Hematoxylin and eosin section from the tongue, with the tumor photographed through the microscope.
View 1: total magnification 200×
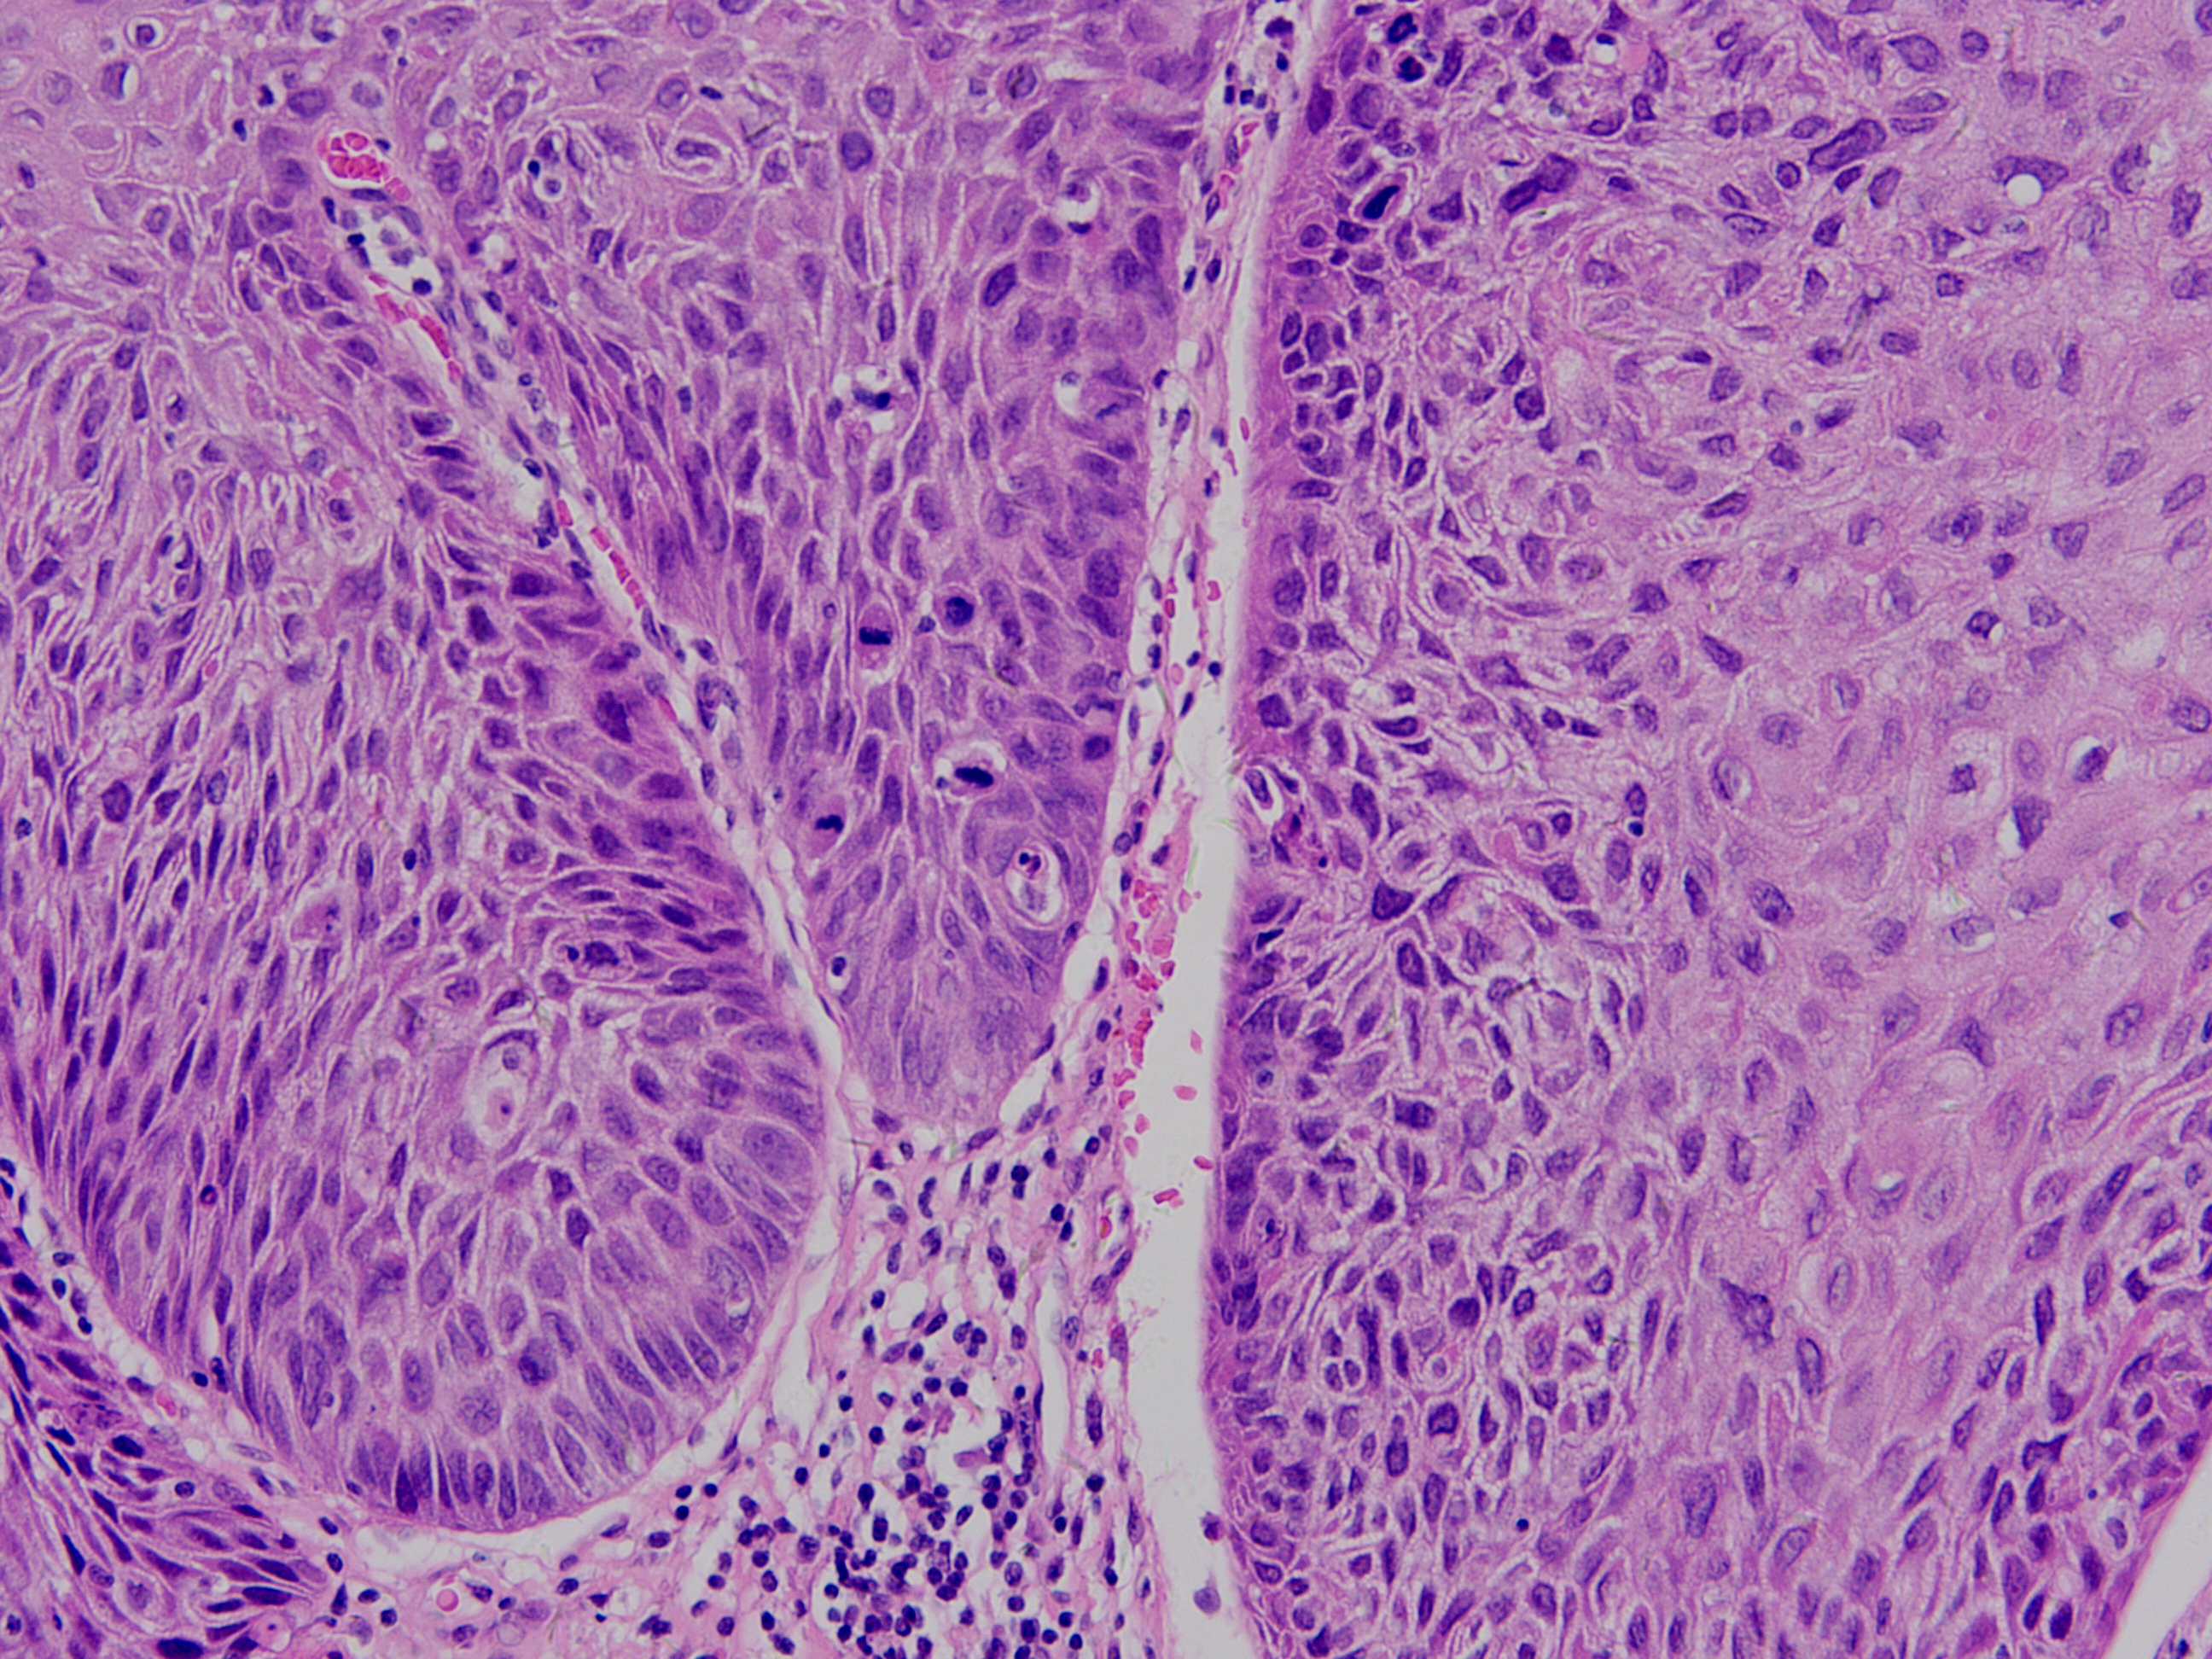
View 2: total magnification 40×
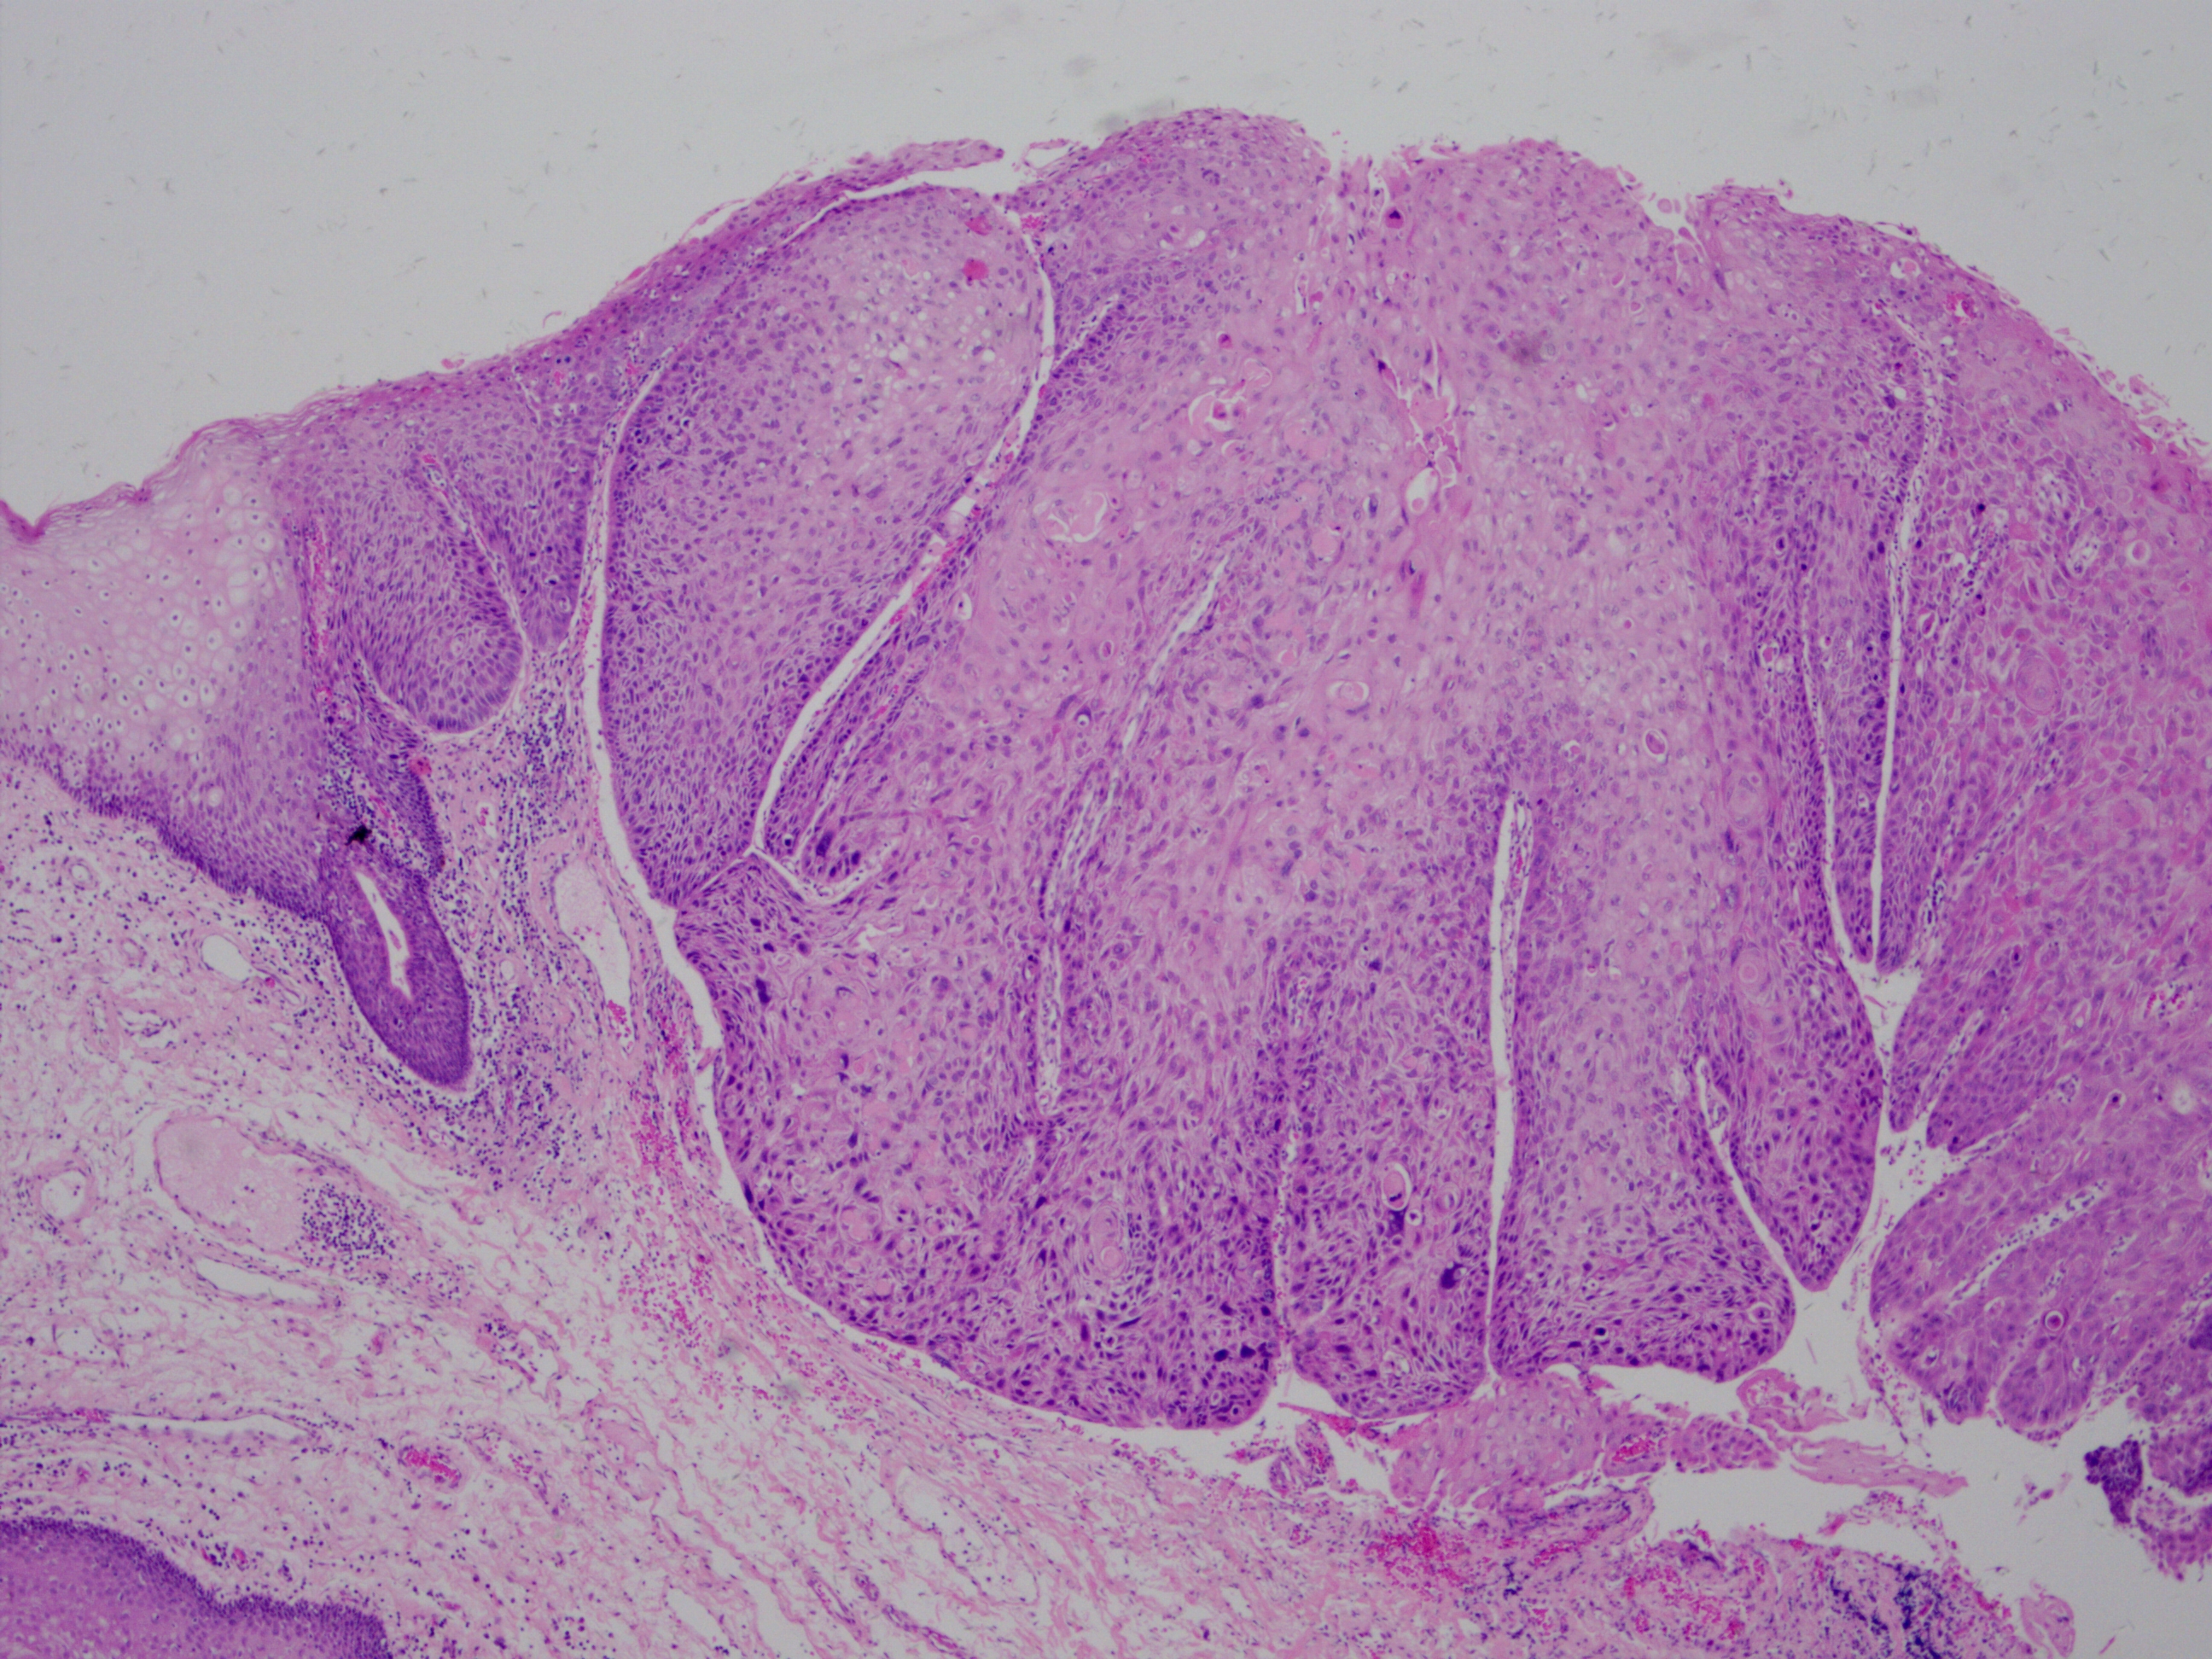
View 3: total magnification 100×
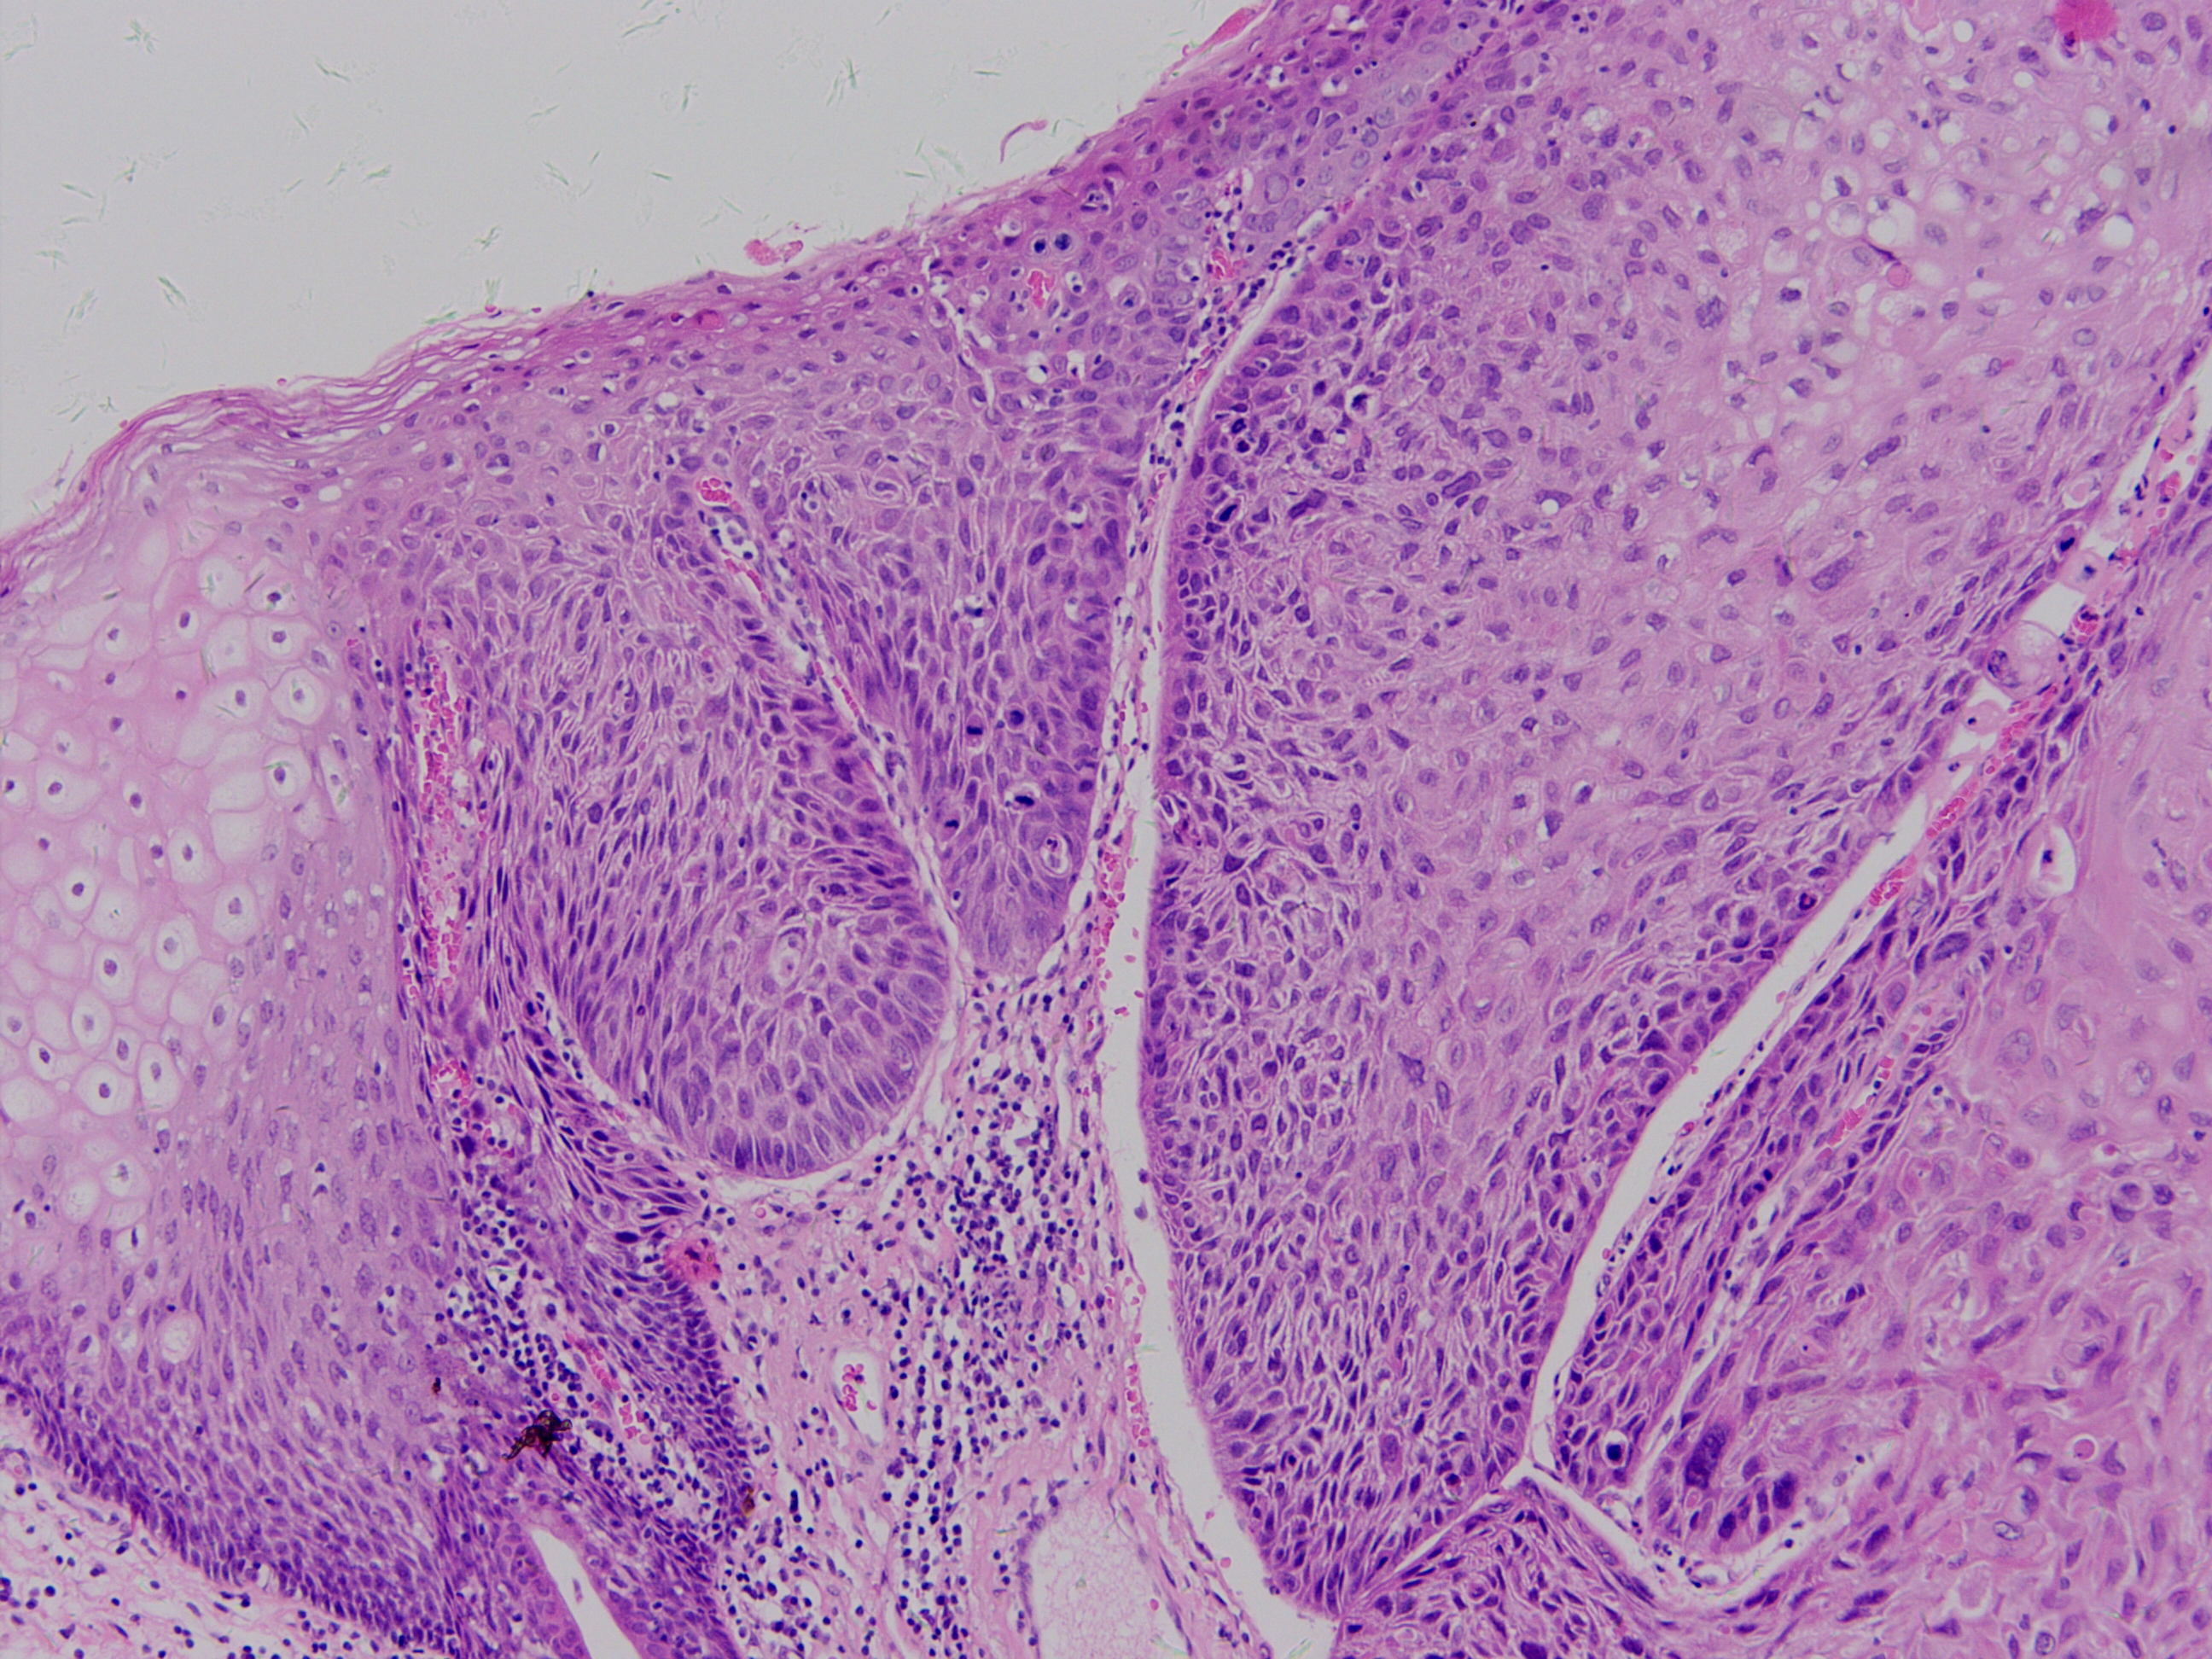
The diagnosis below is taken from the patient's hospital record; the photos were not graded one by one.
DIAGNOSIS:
Squamous cell carcinoma (SCC), well differentiated.